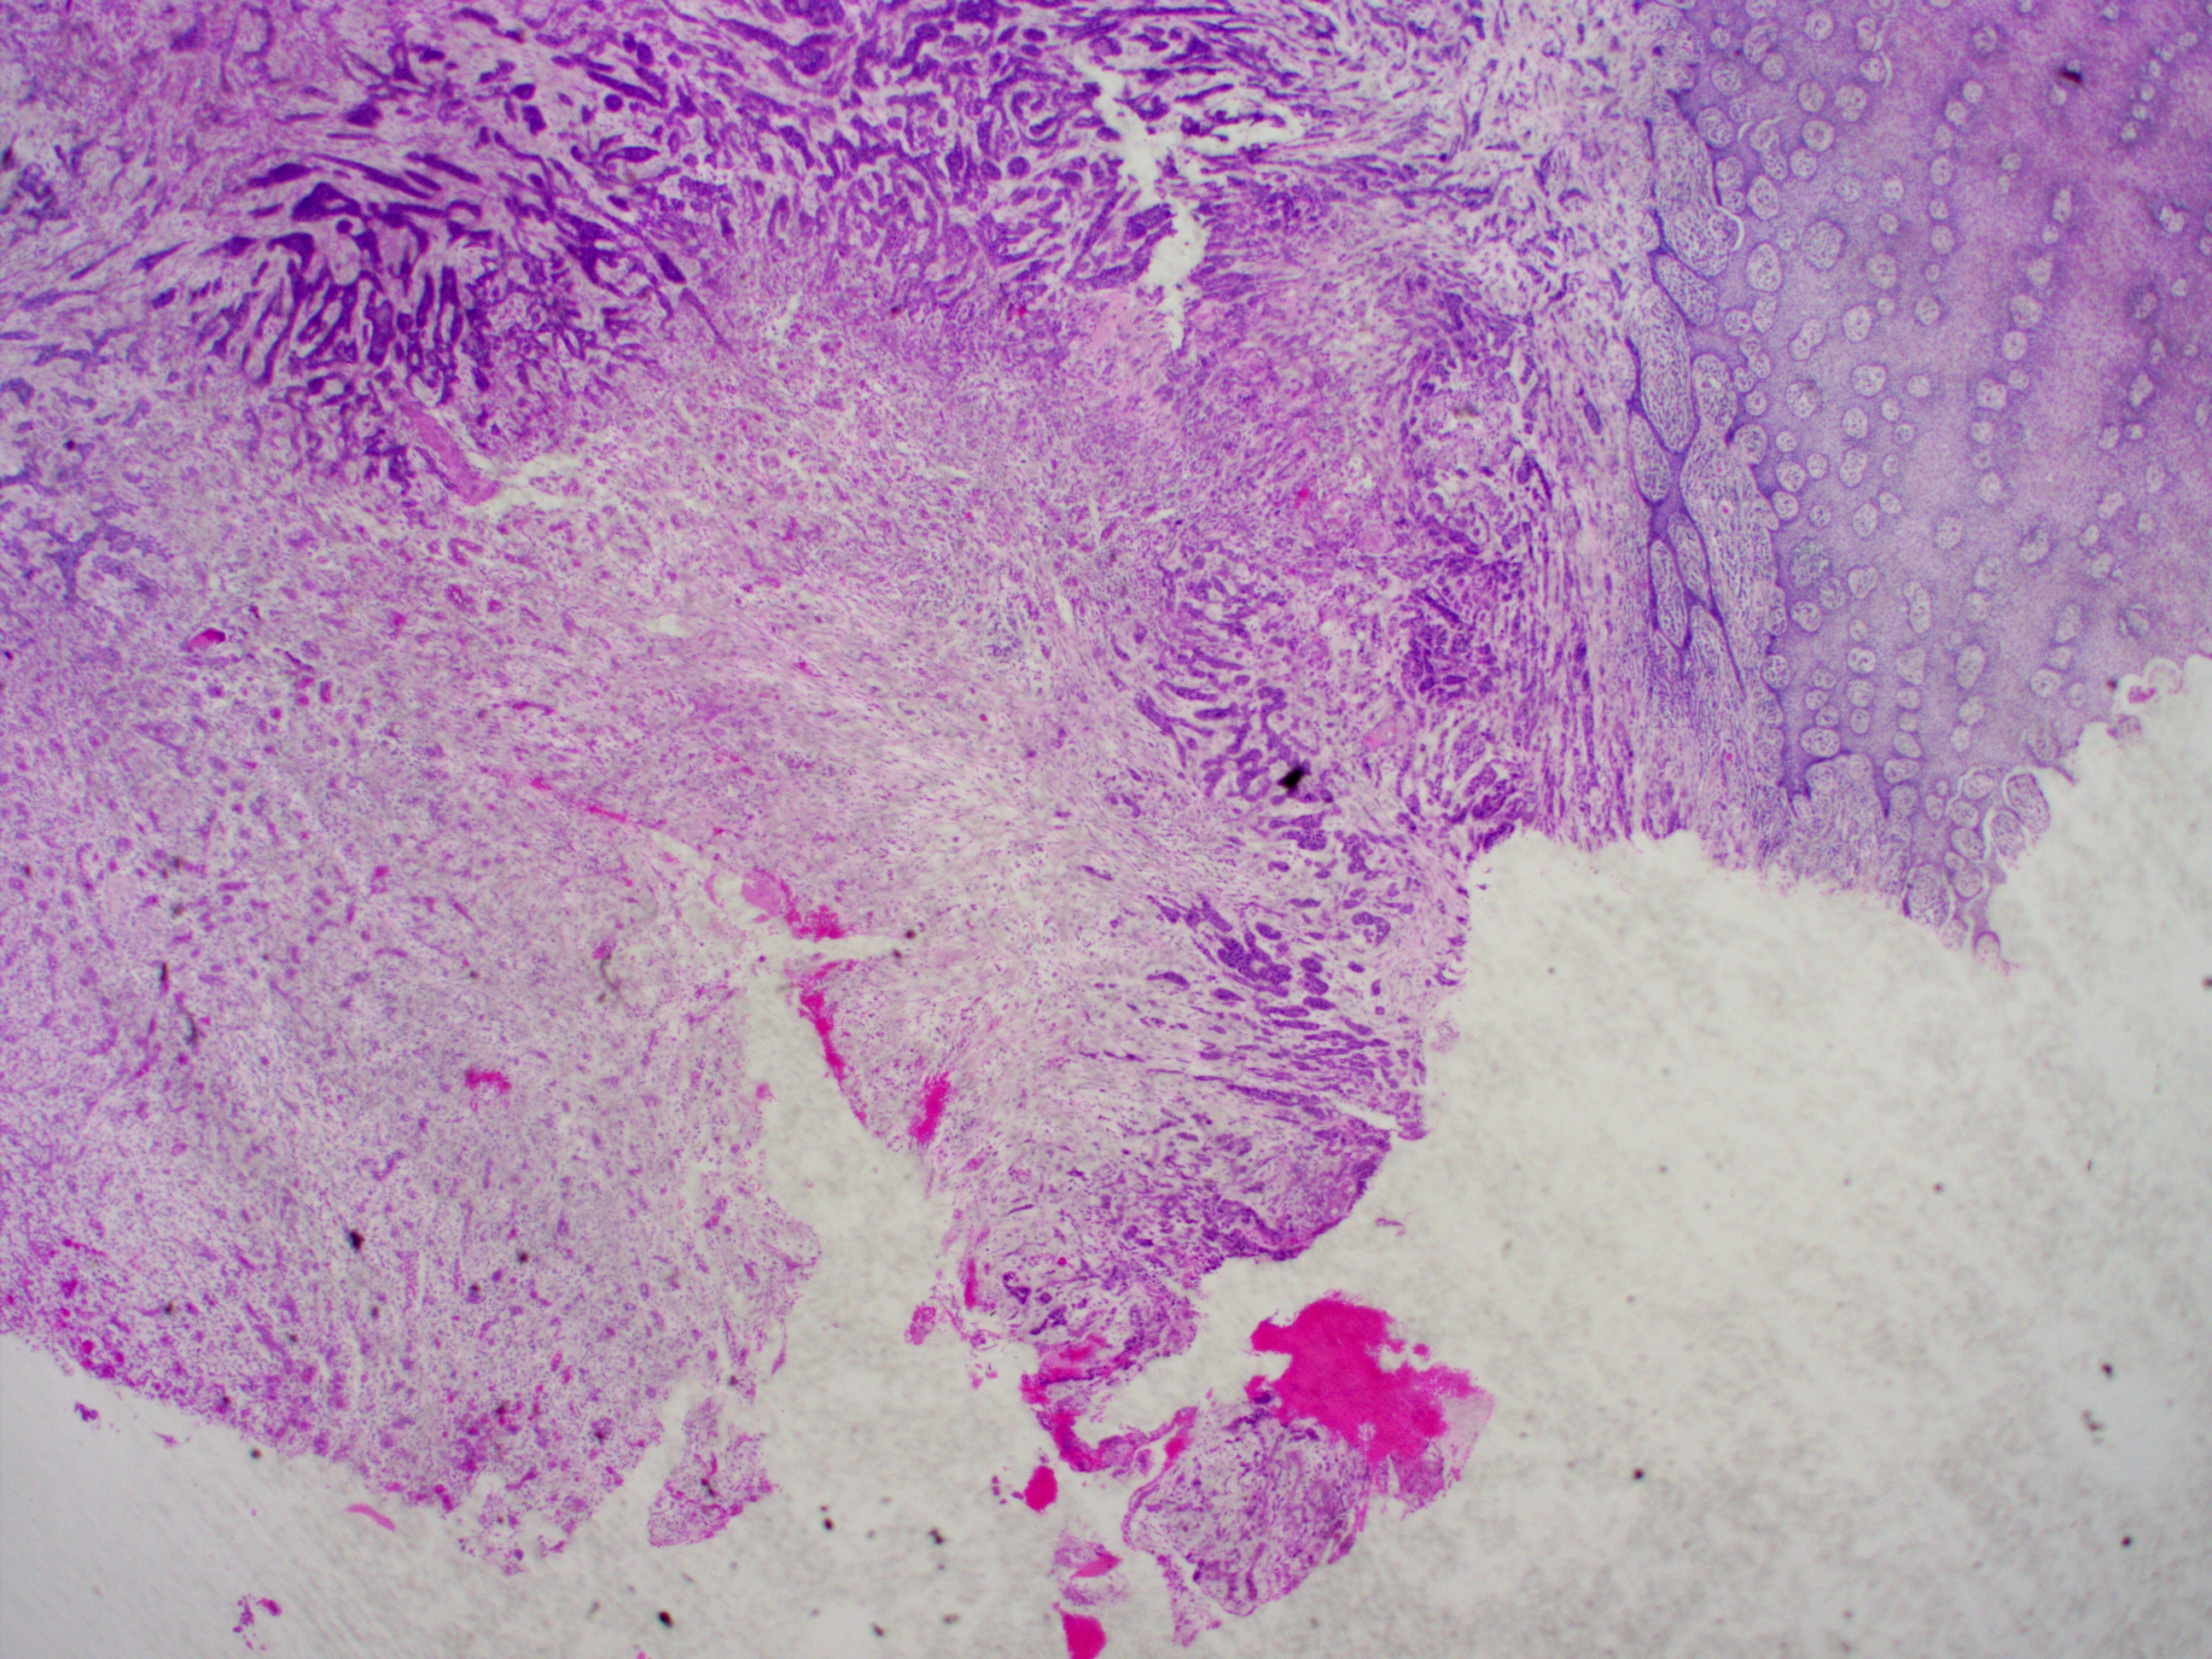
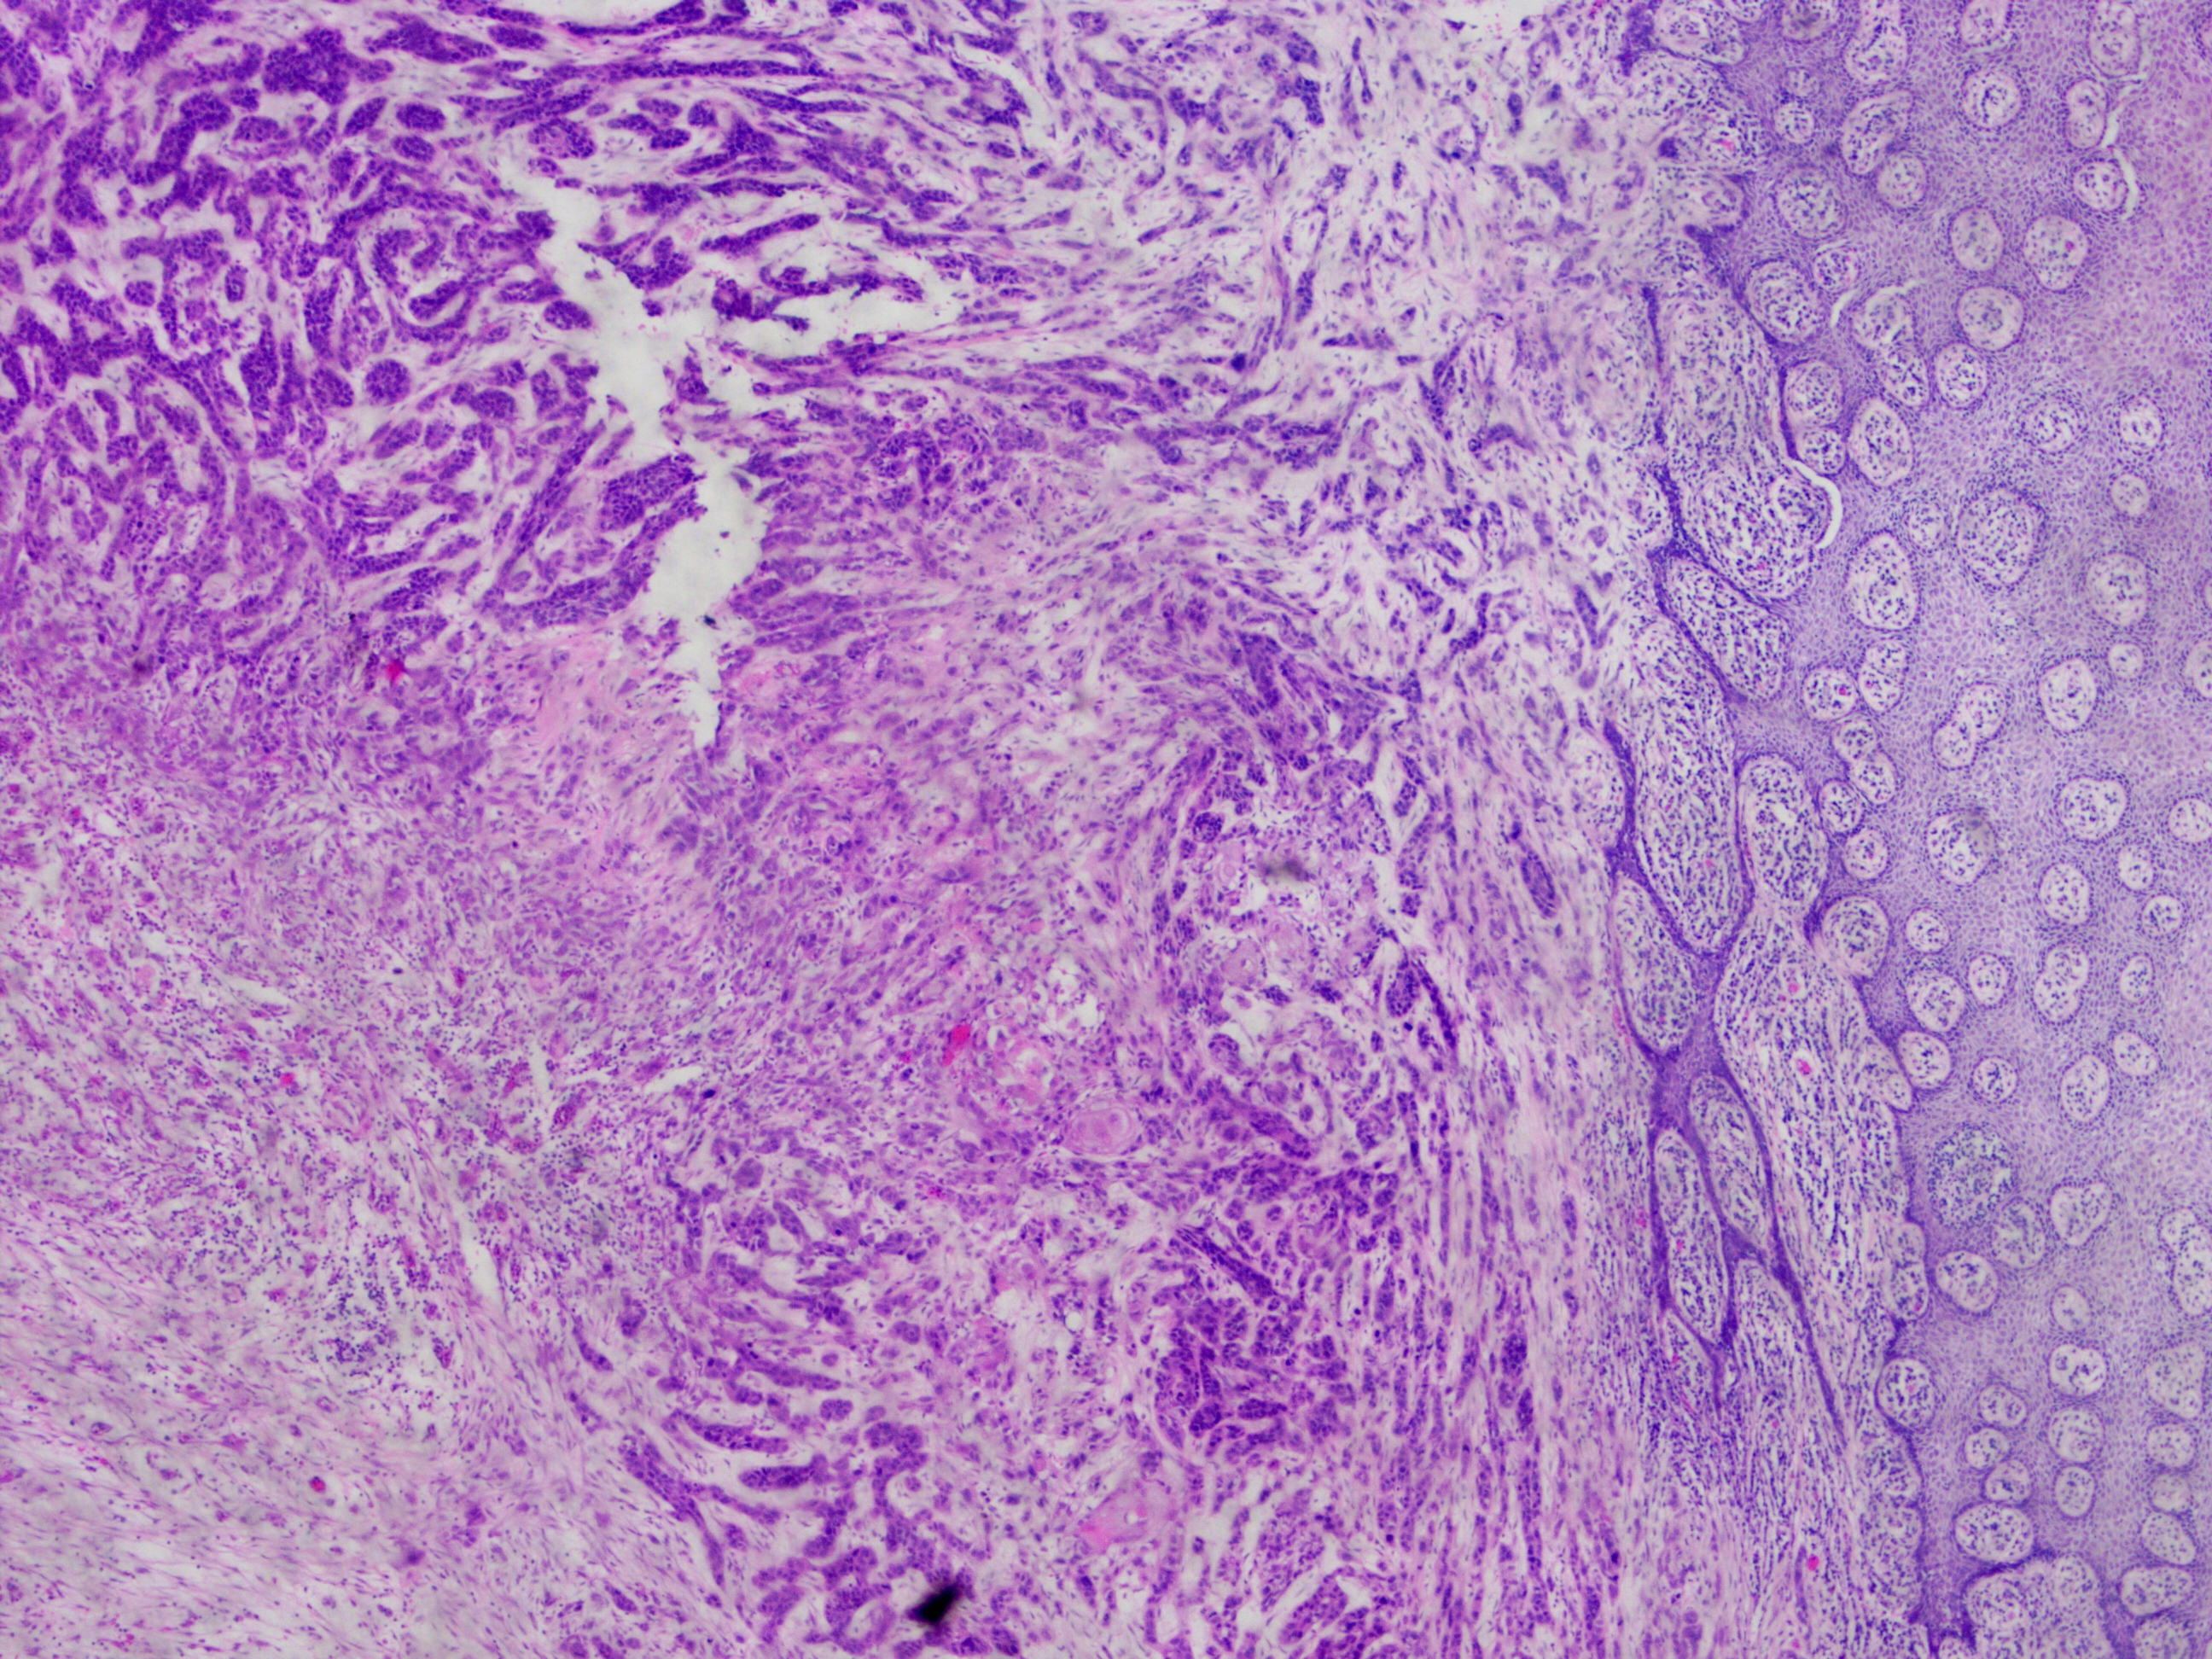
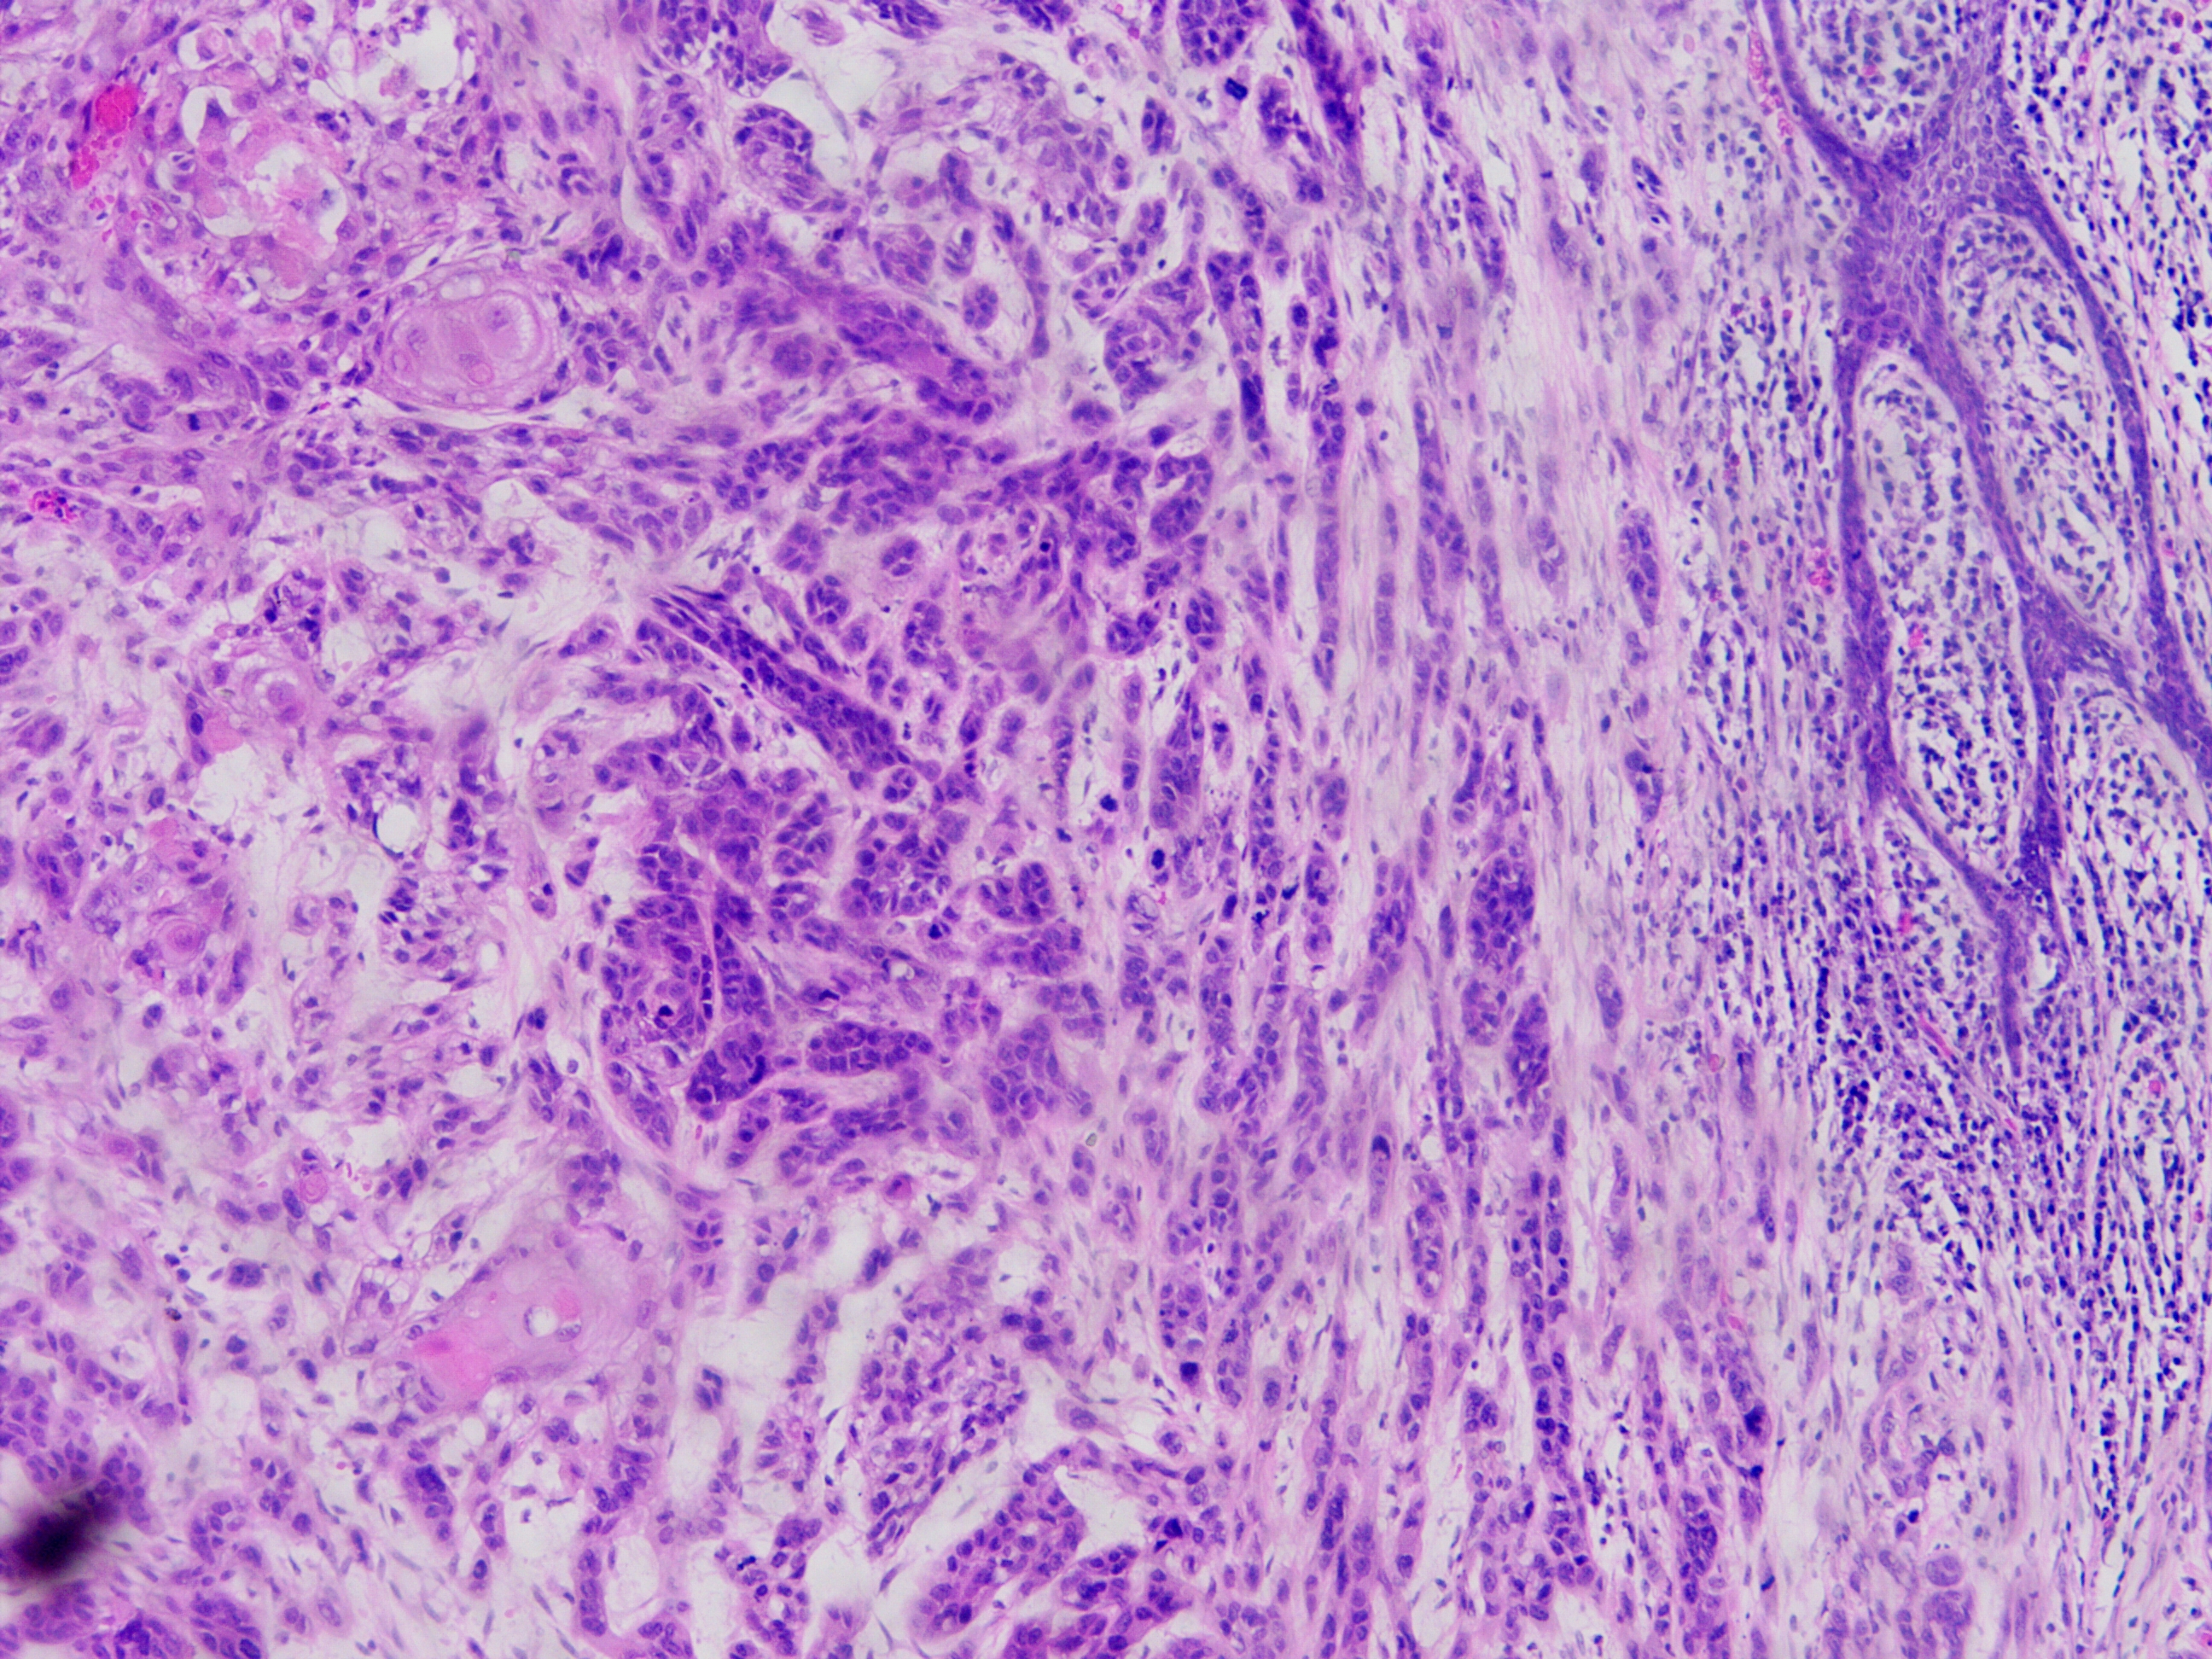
Histology of a lesion of the gingiva or jaw (H&E). The pathologist photographed the lesion using 2x, 4x and 10x objectives, in that order.
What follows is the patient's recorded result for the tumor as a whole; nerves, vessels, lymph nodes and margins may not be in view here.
The patient's tumor was reported as poorly differentiated oral squamous cell carcinoma. The record does not list perineural invasion (PNI), vascular invasion or regional lymph node metastasis. The record gives the surgical margin as clear of tumor.